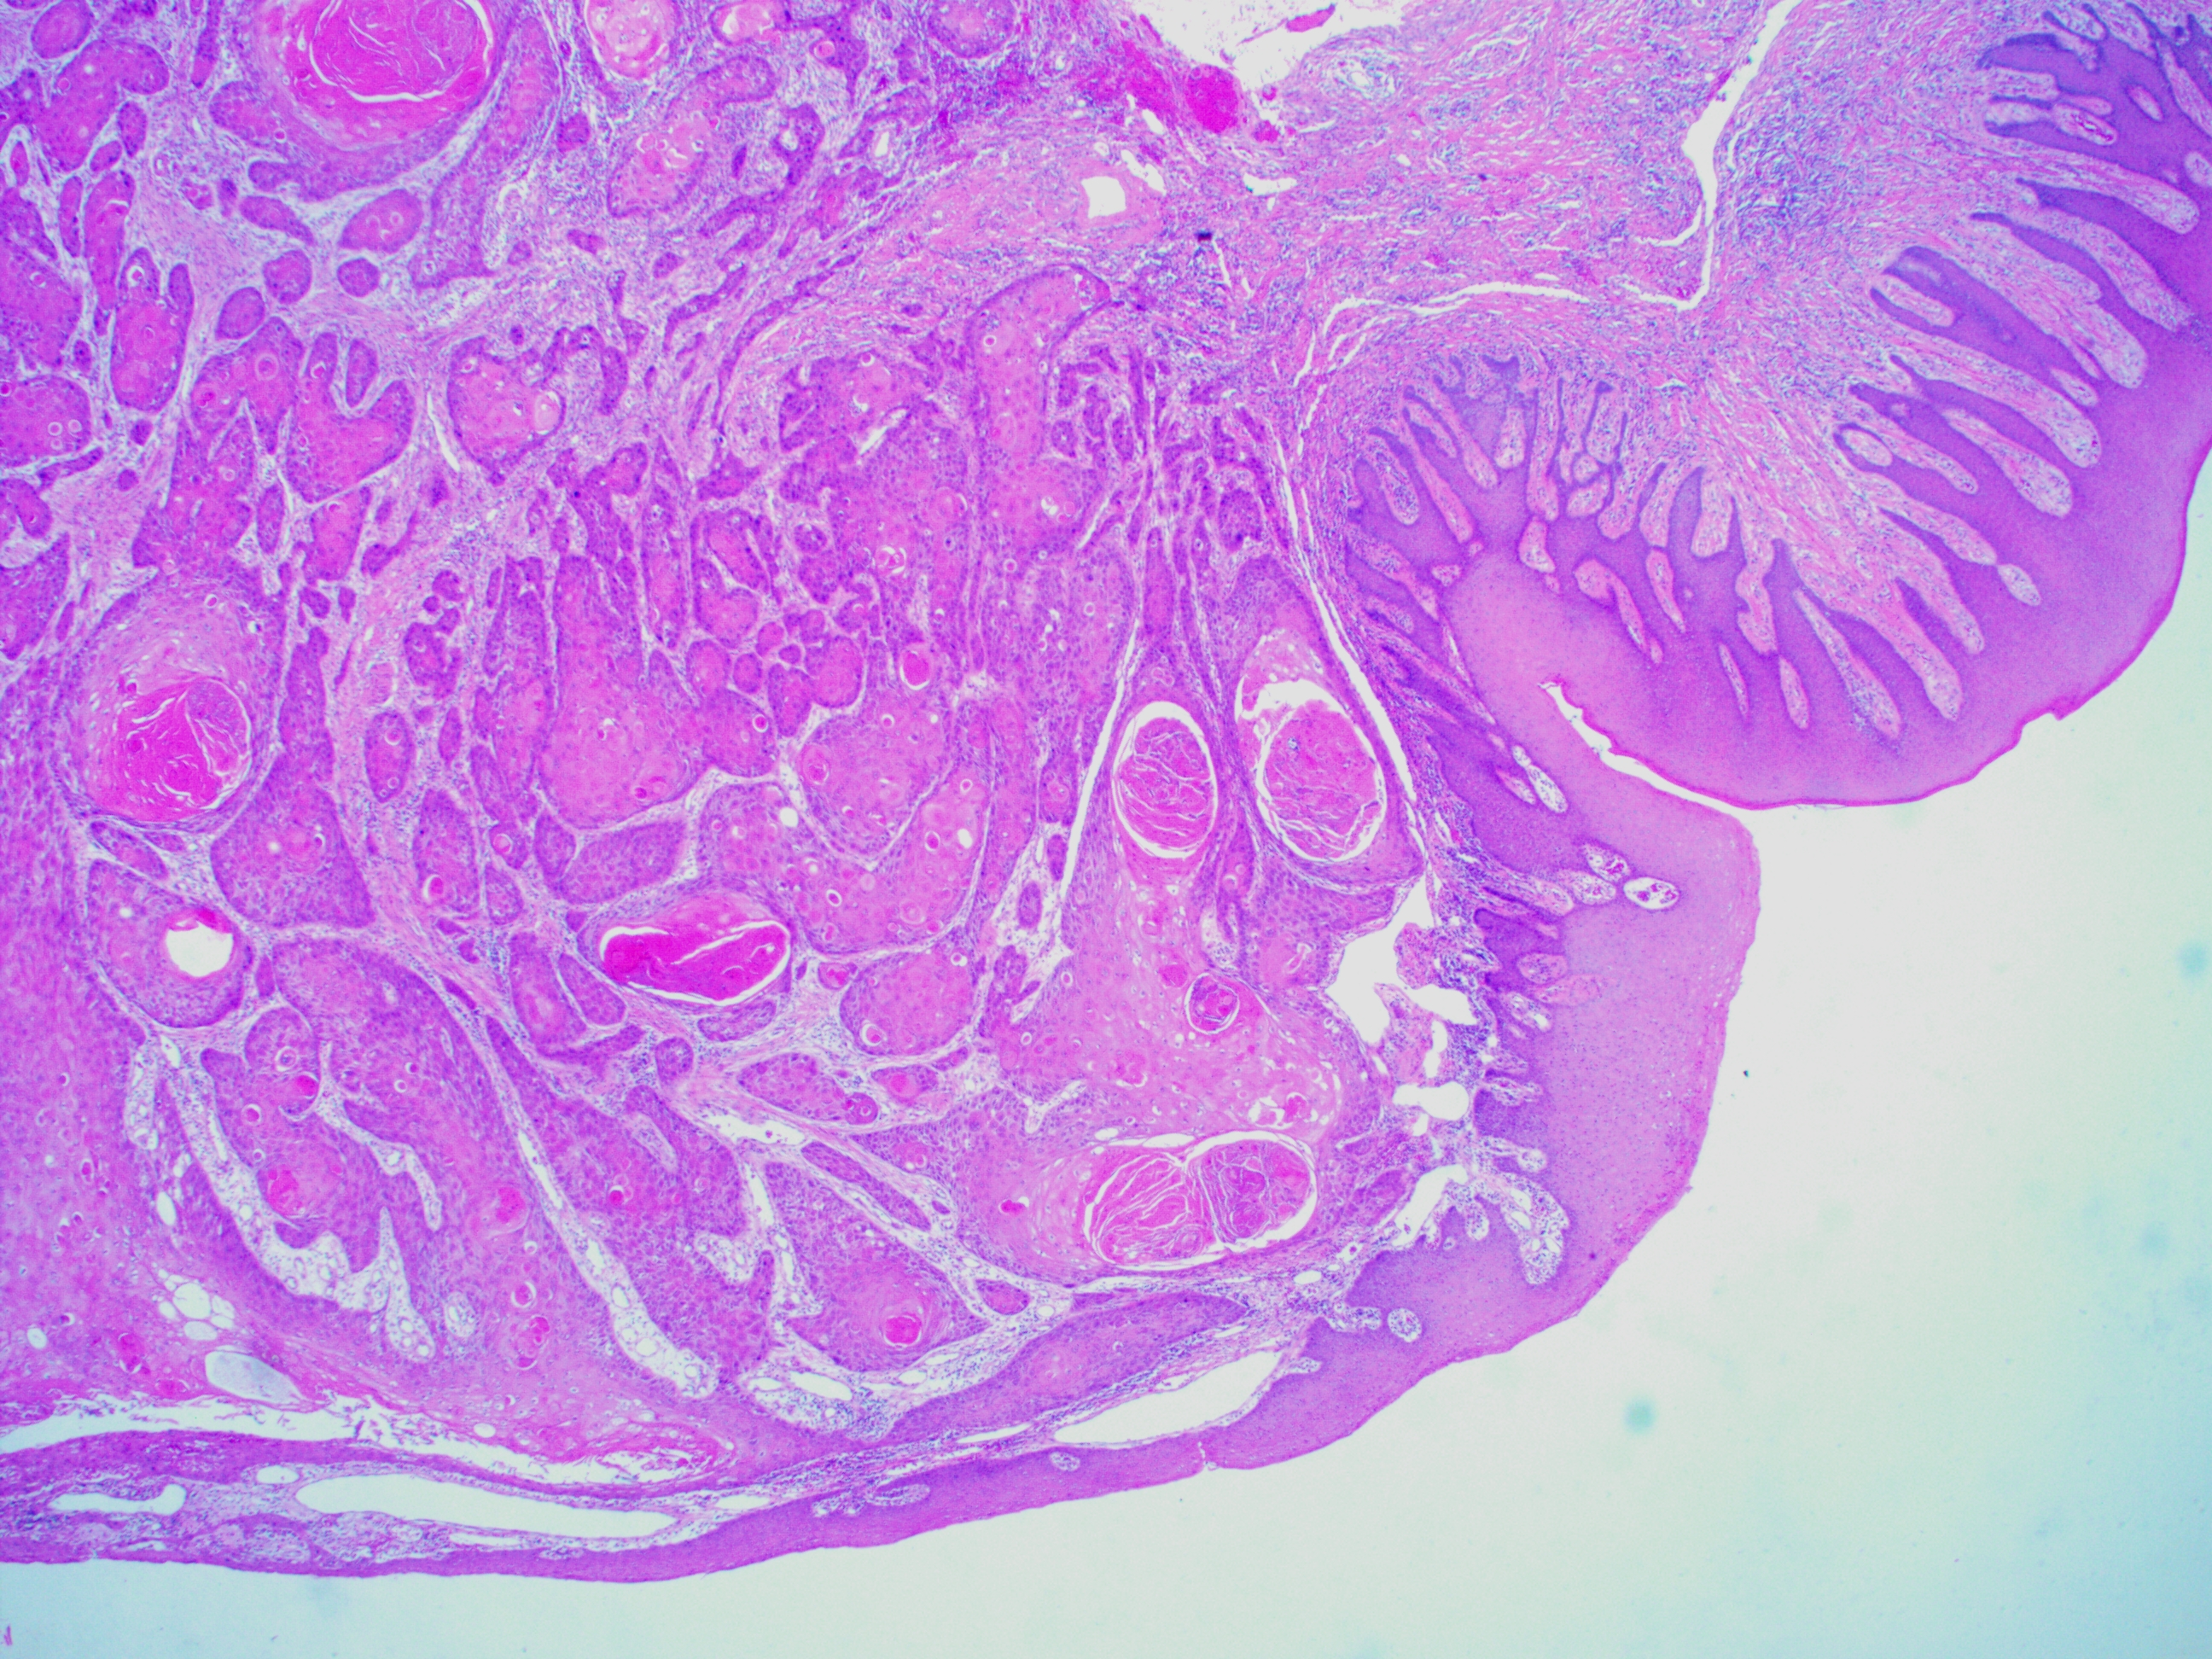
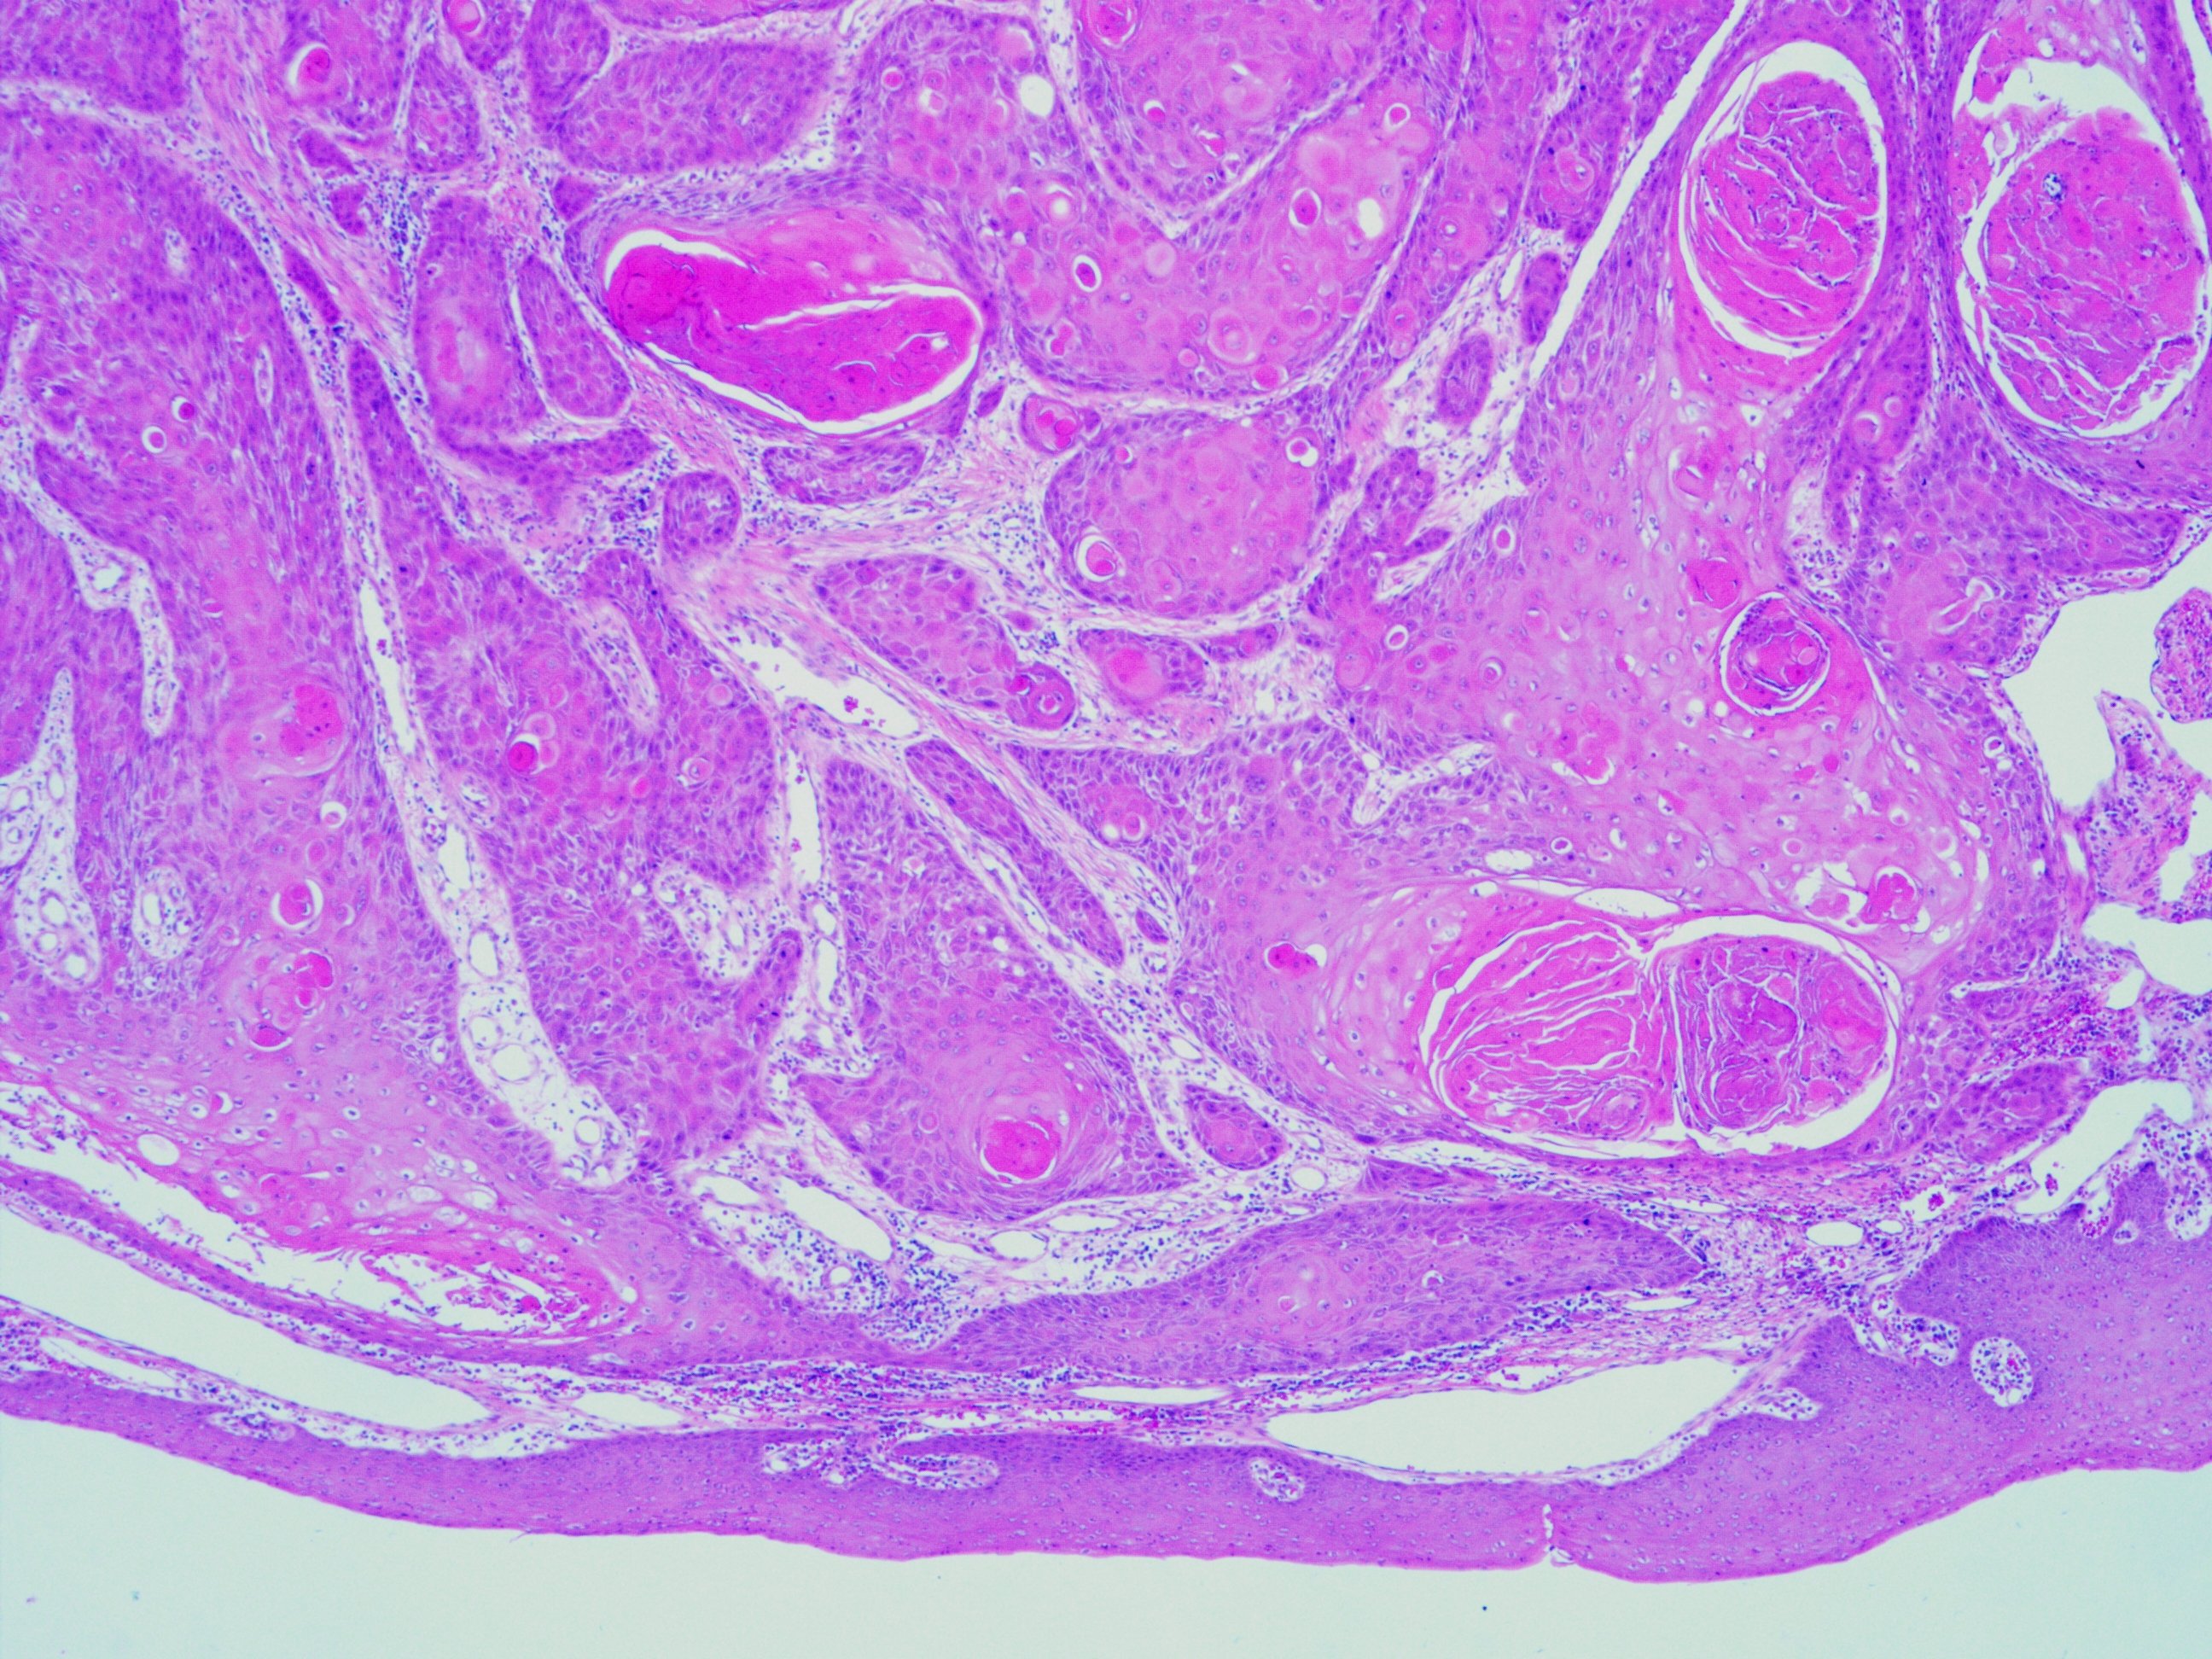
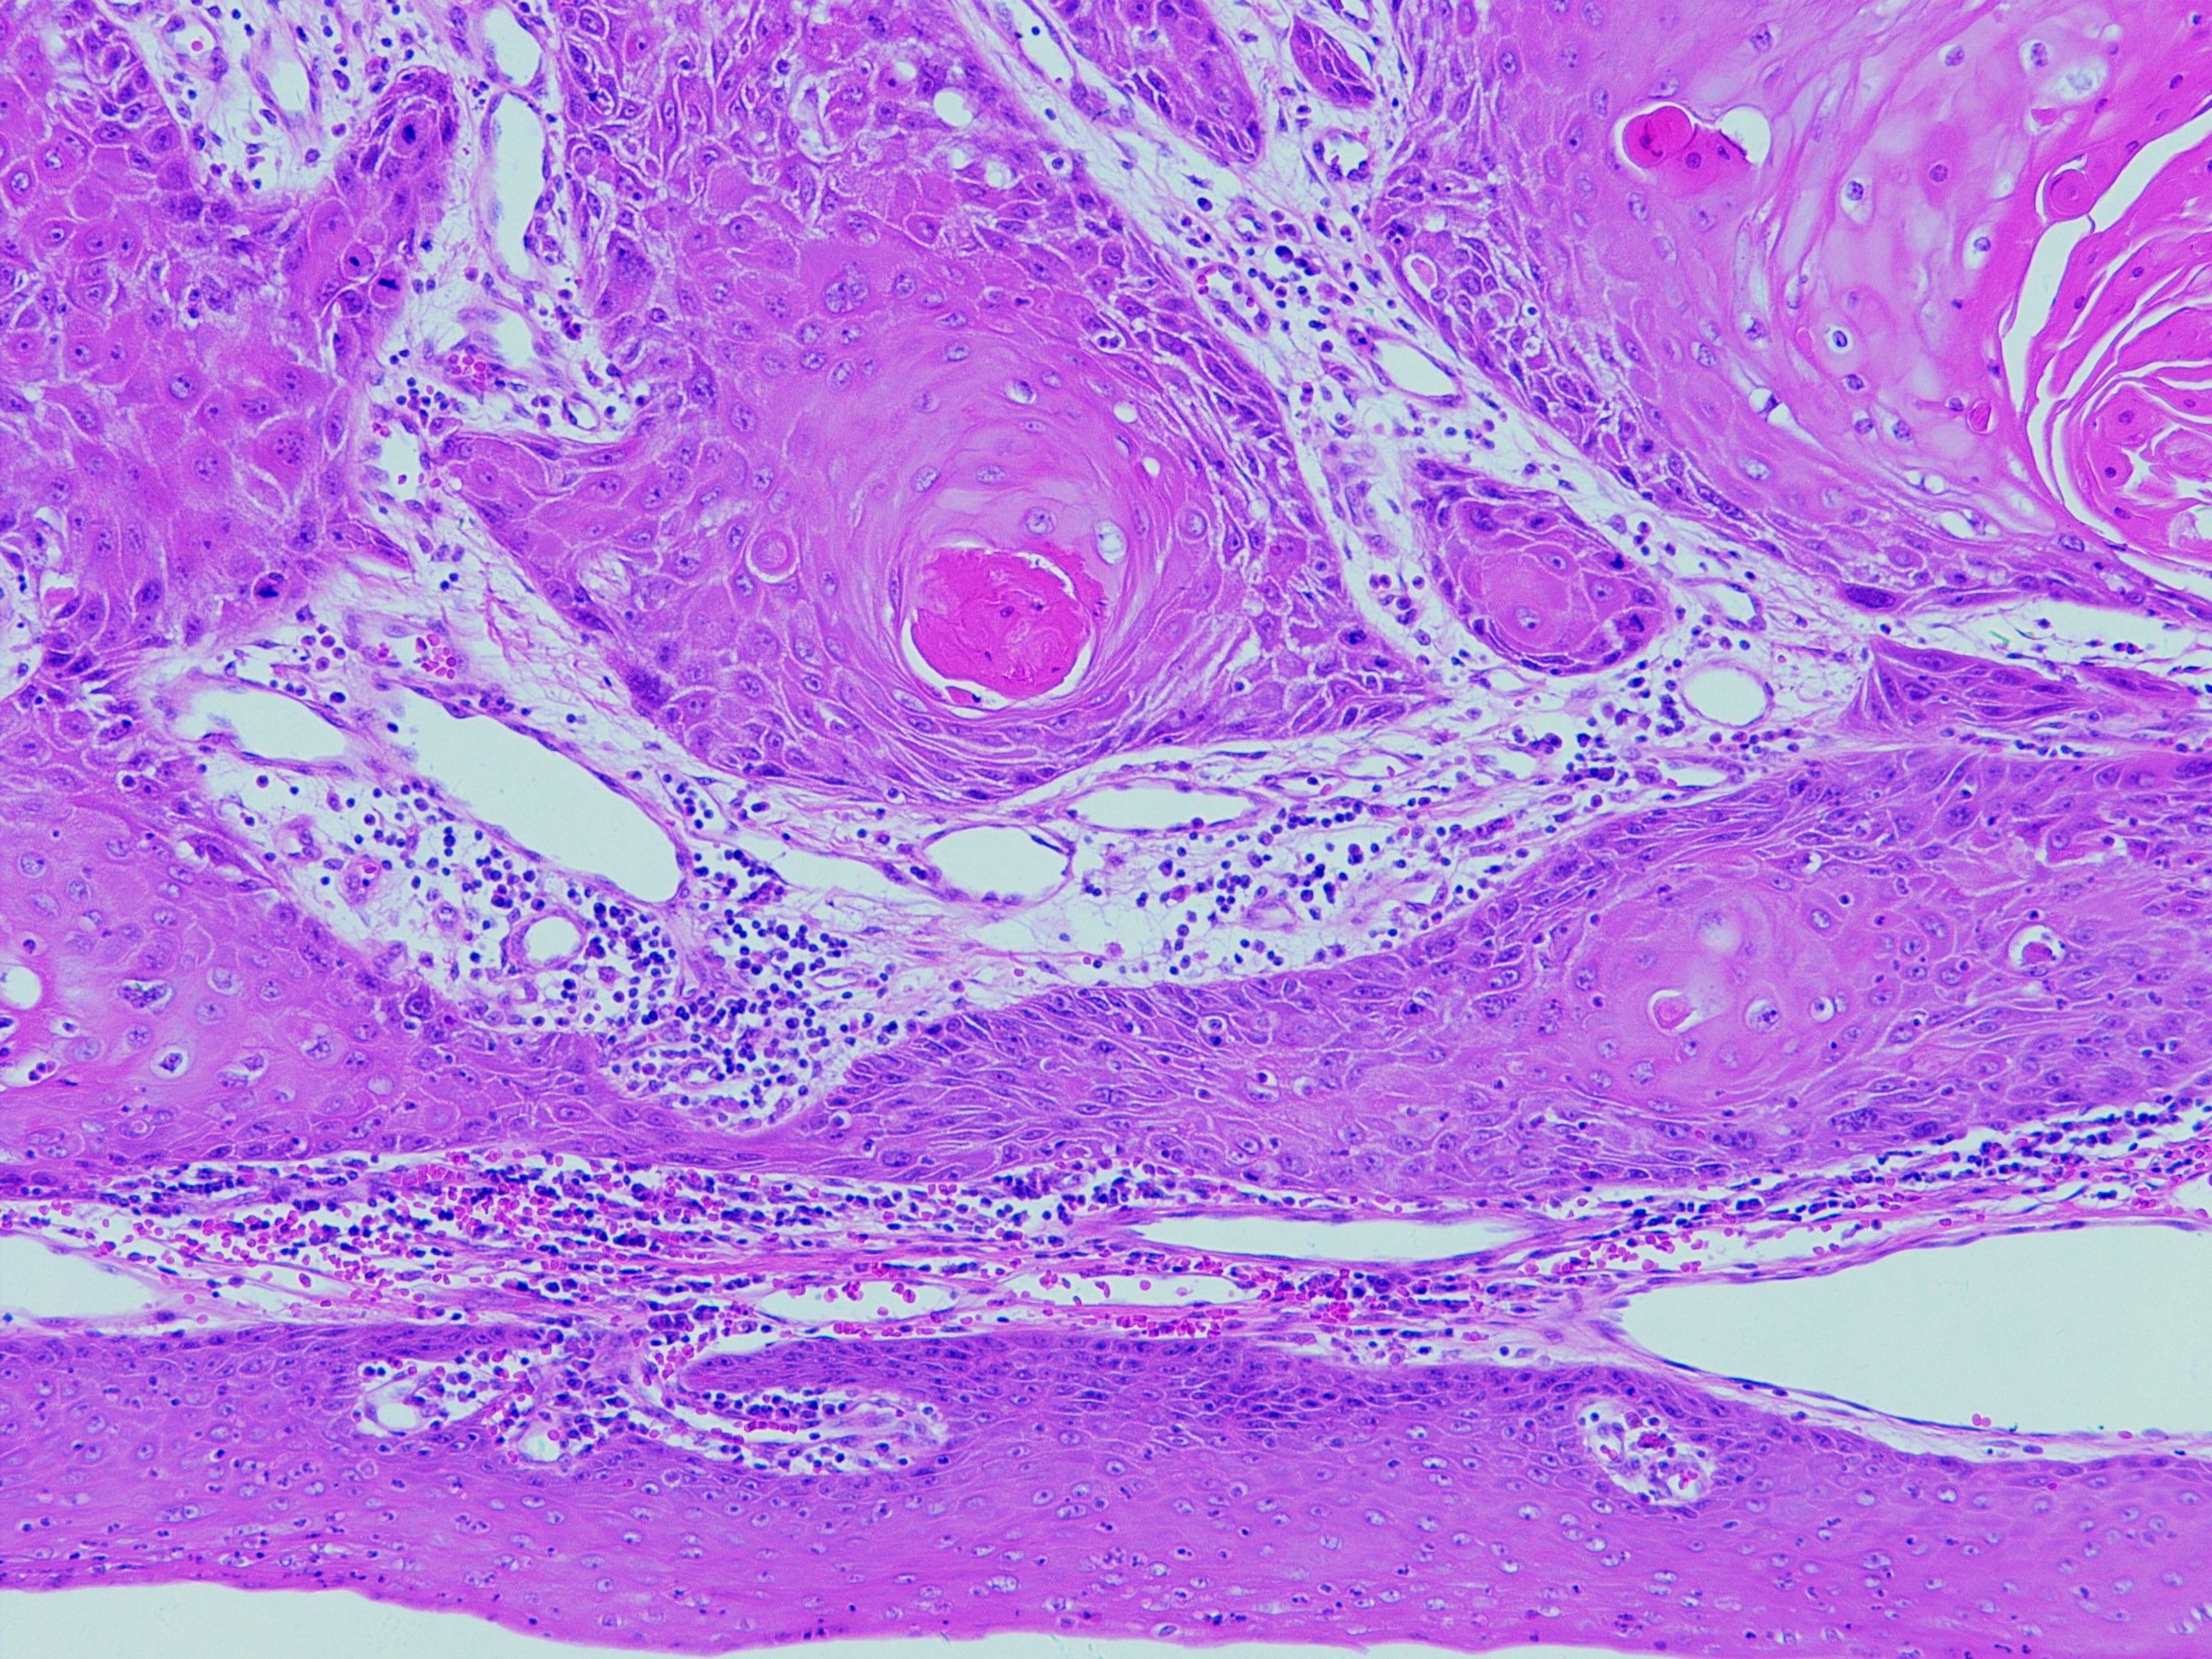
H&E section from the tongue showing the tumor at ×20, ×40 and ×100, in that order.
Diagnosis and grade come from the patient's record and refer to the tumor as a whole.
The recorded diagnosis is well differentiated squamous cell carcinoma of the tongue.